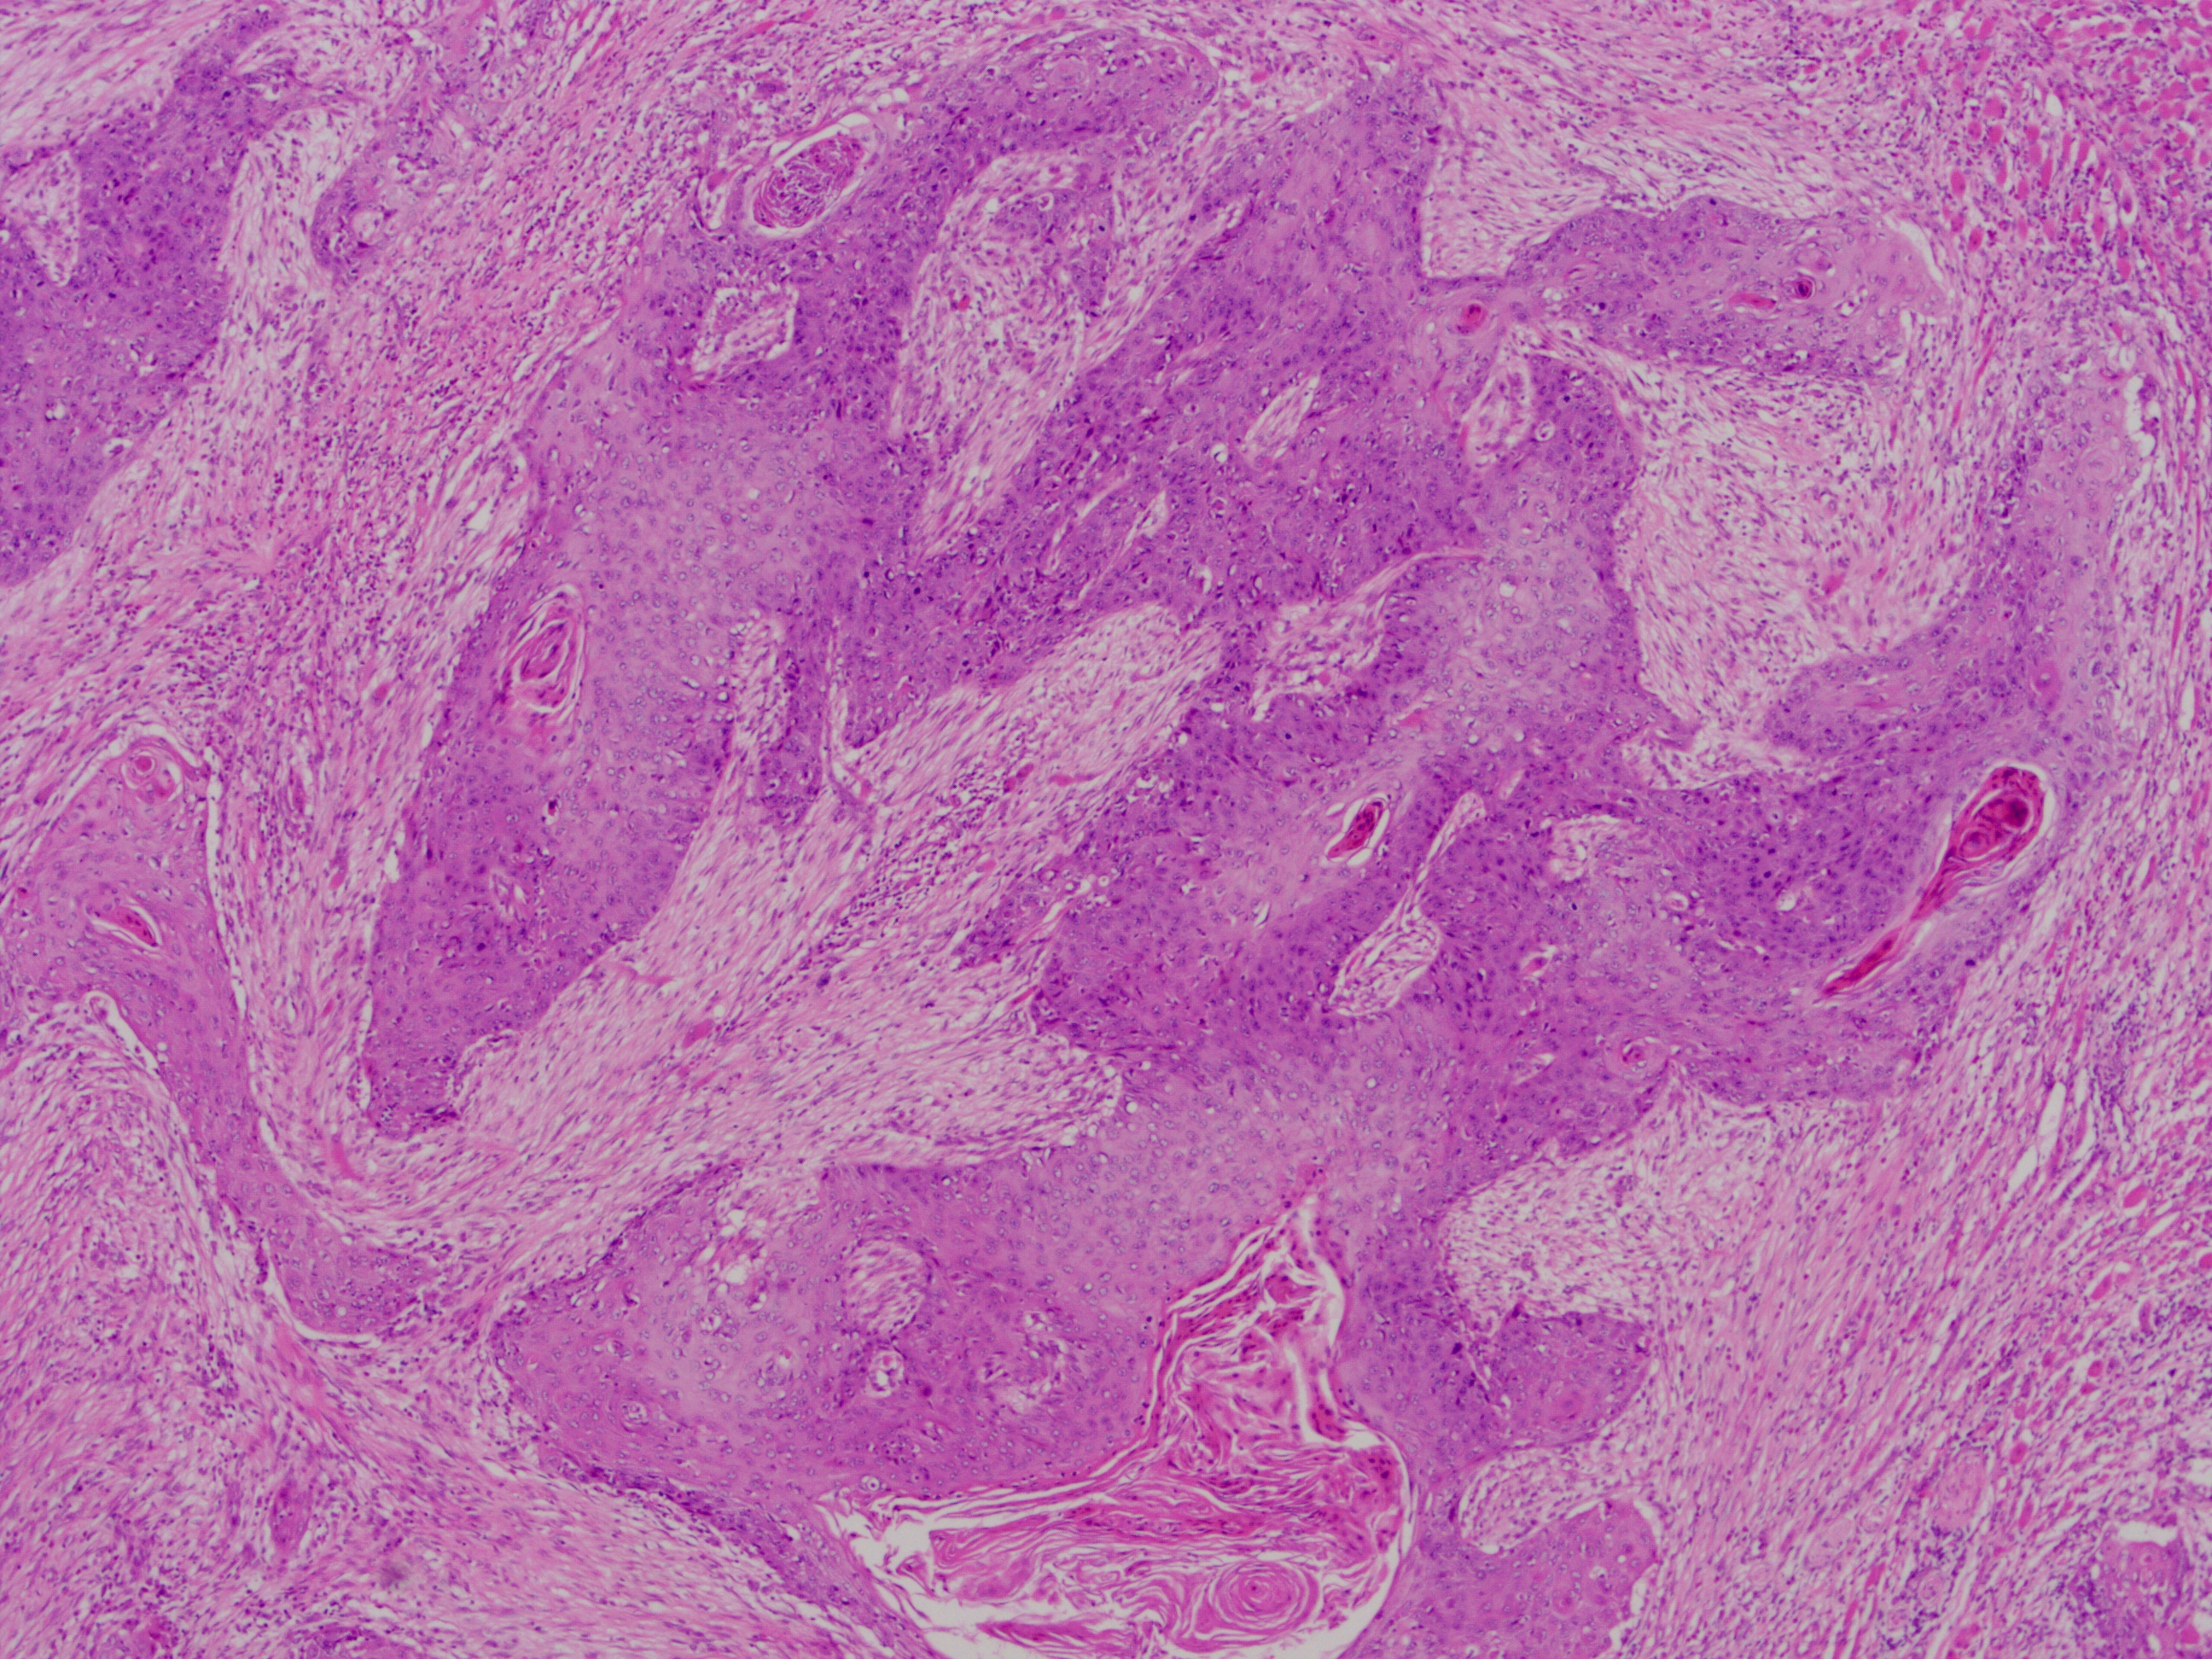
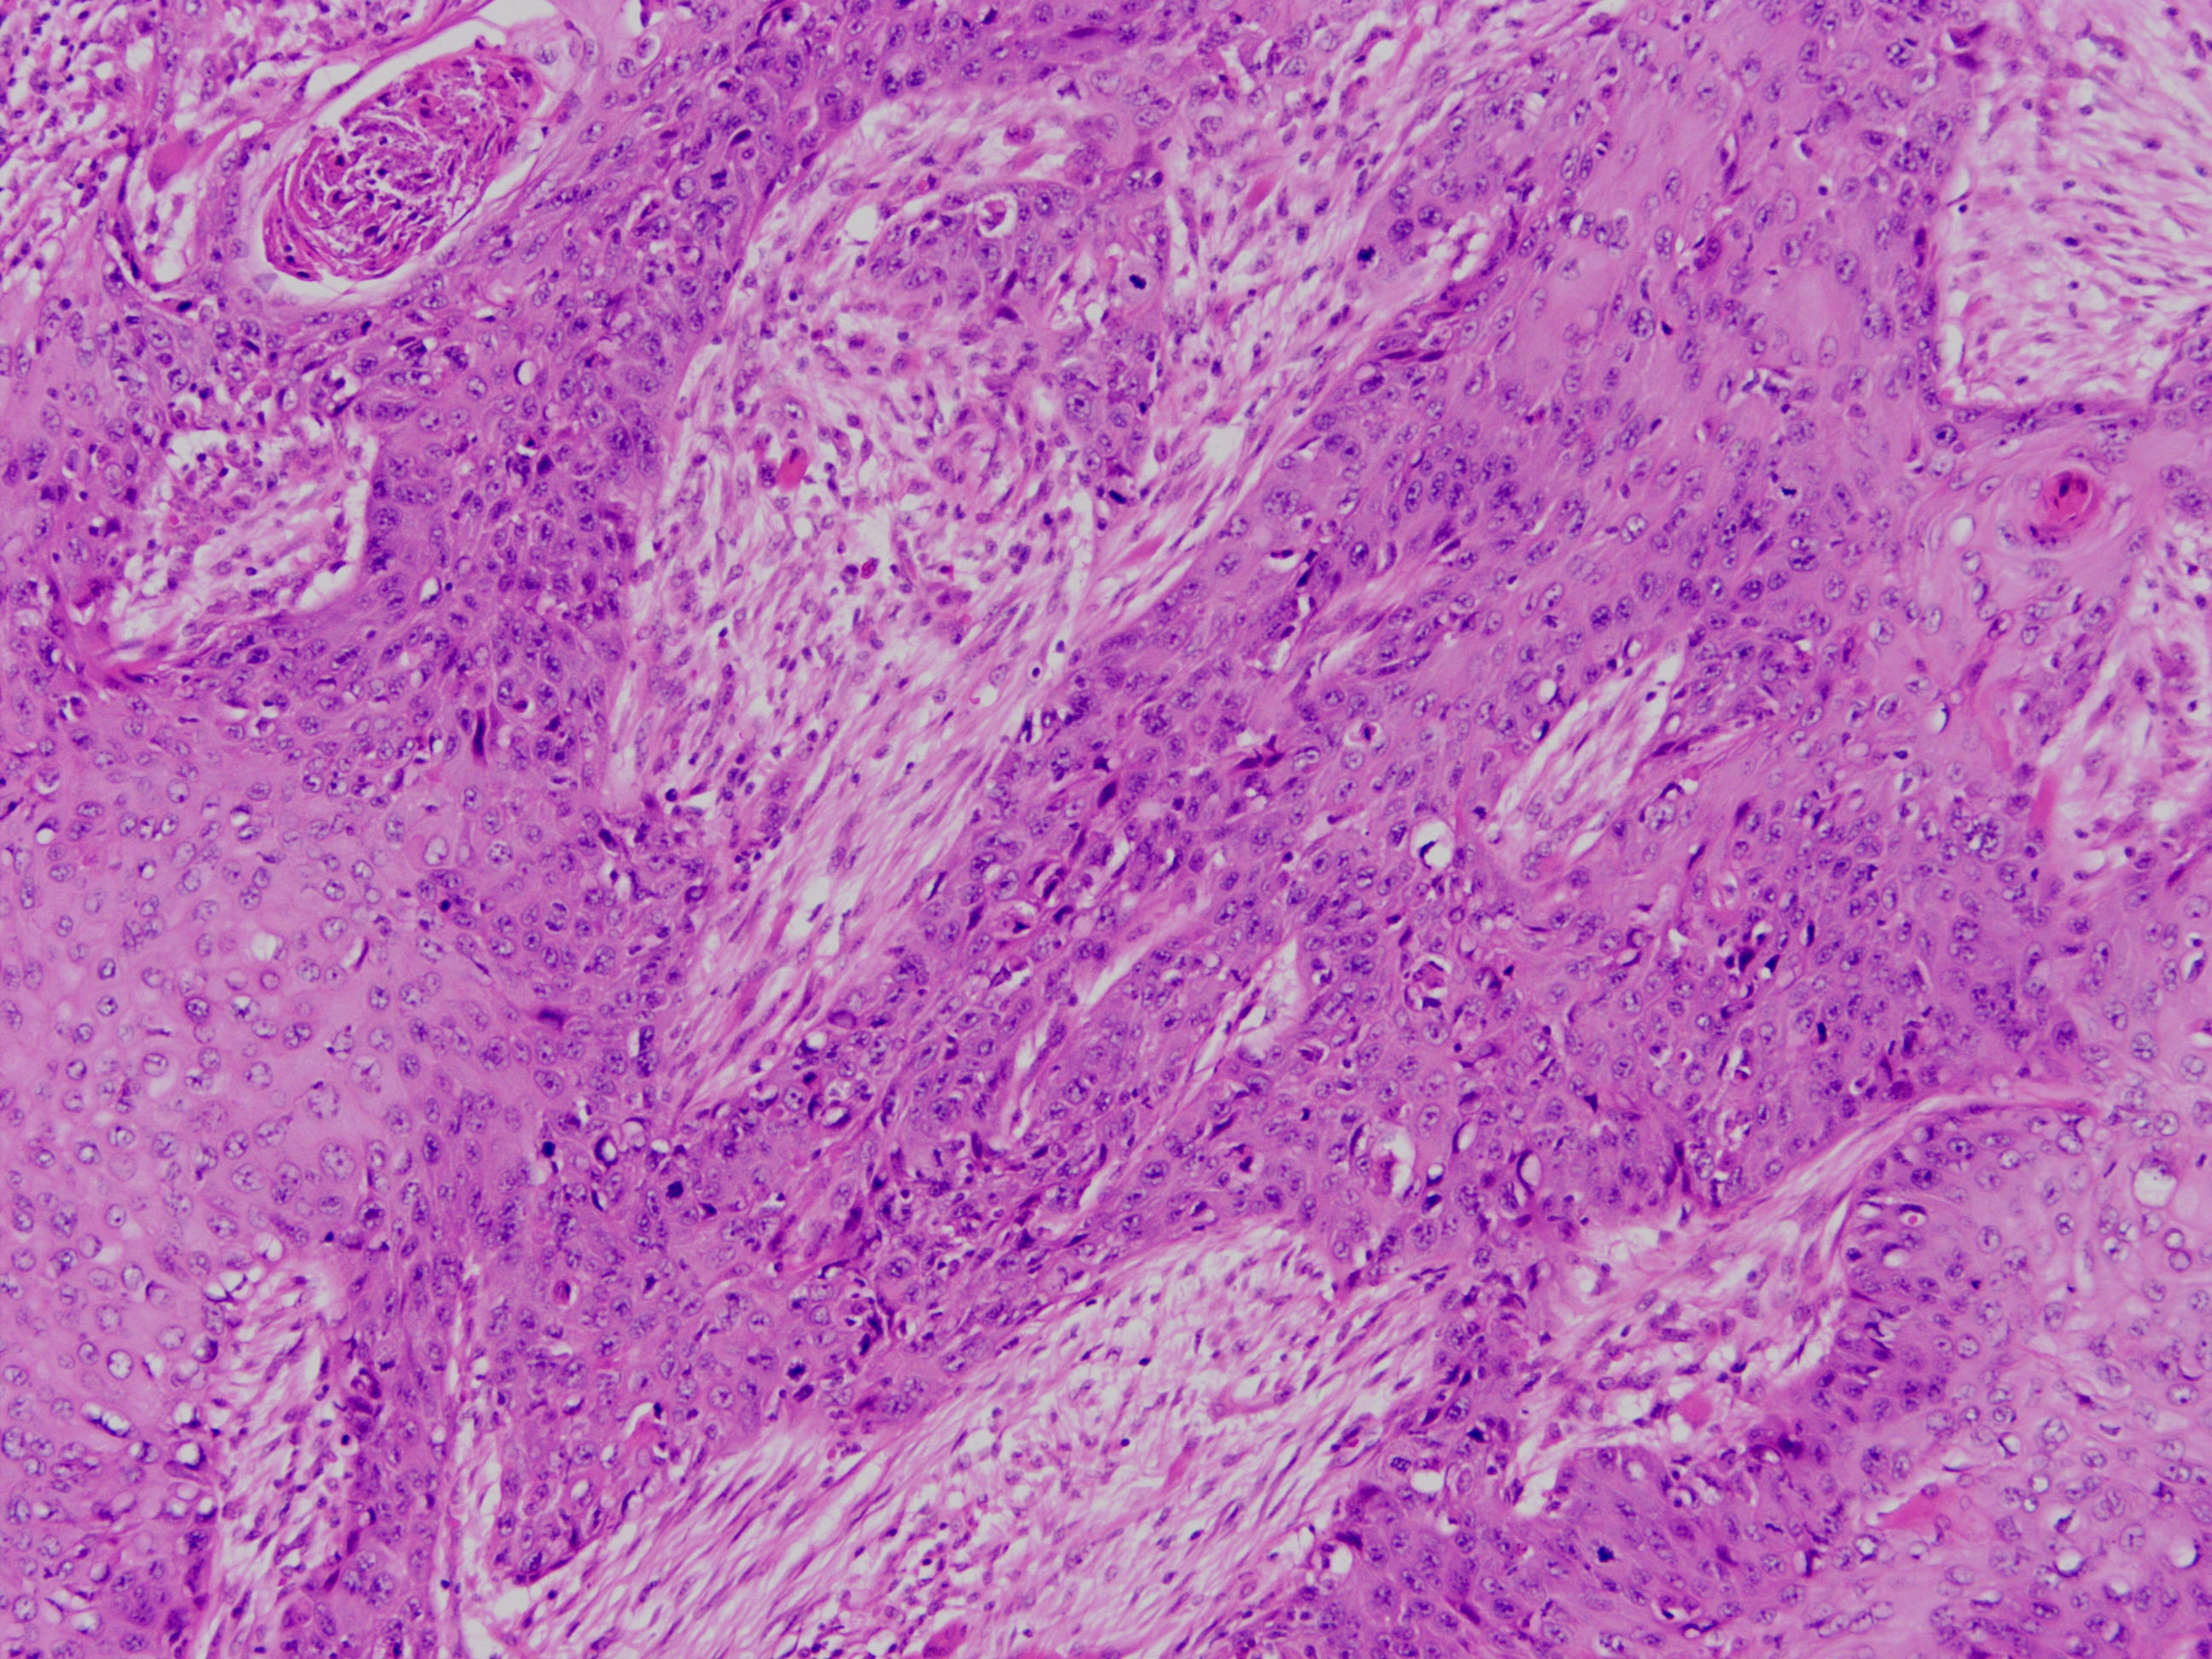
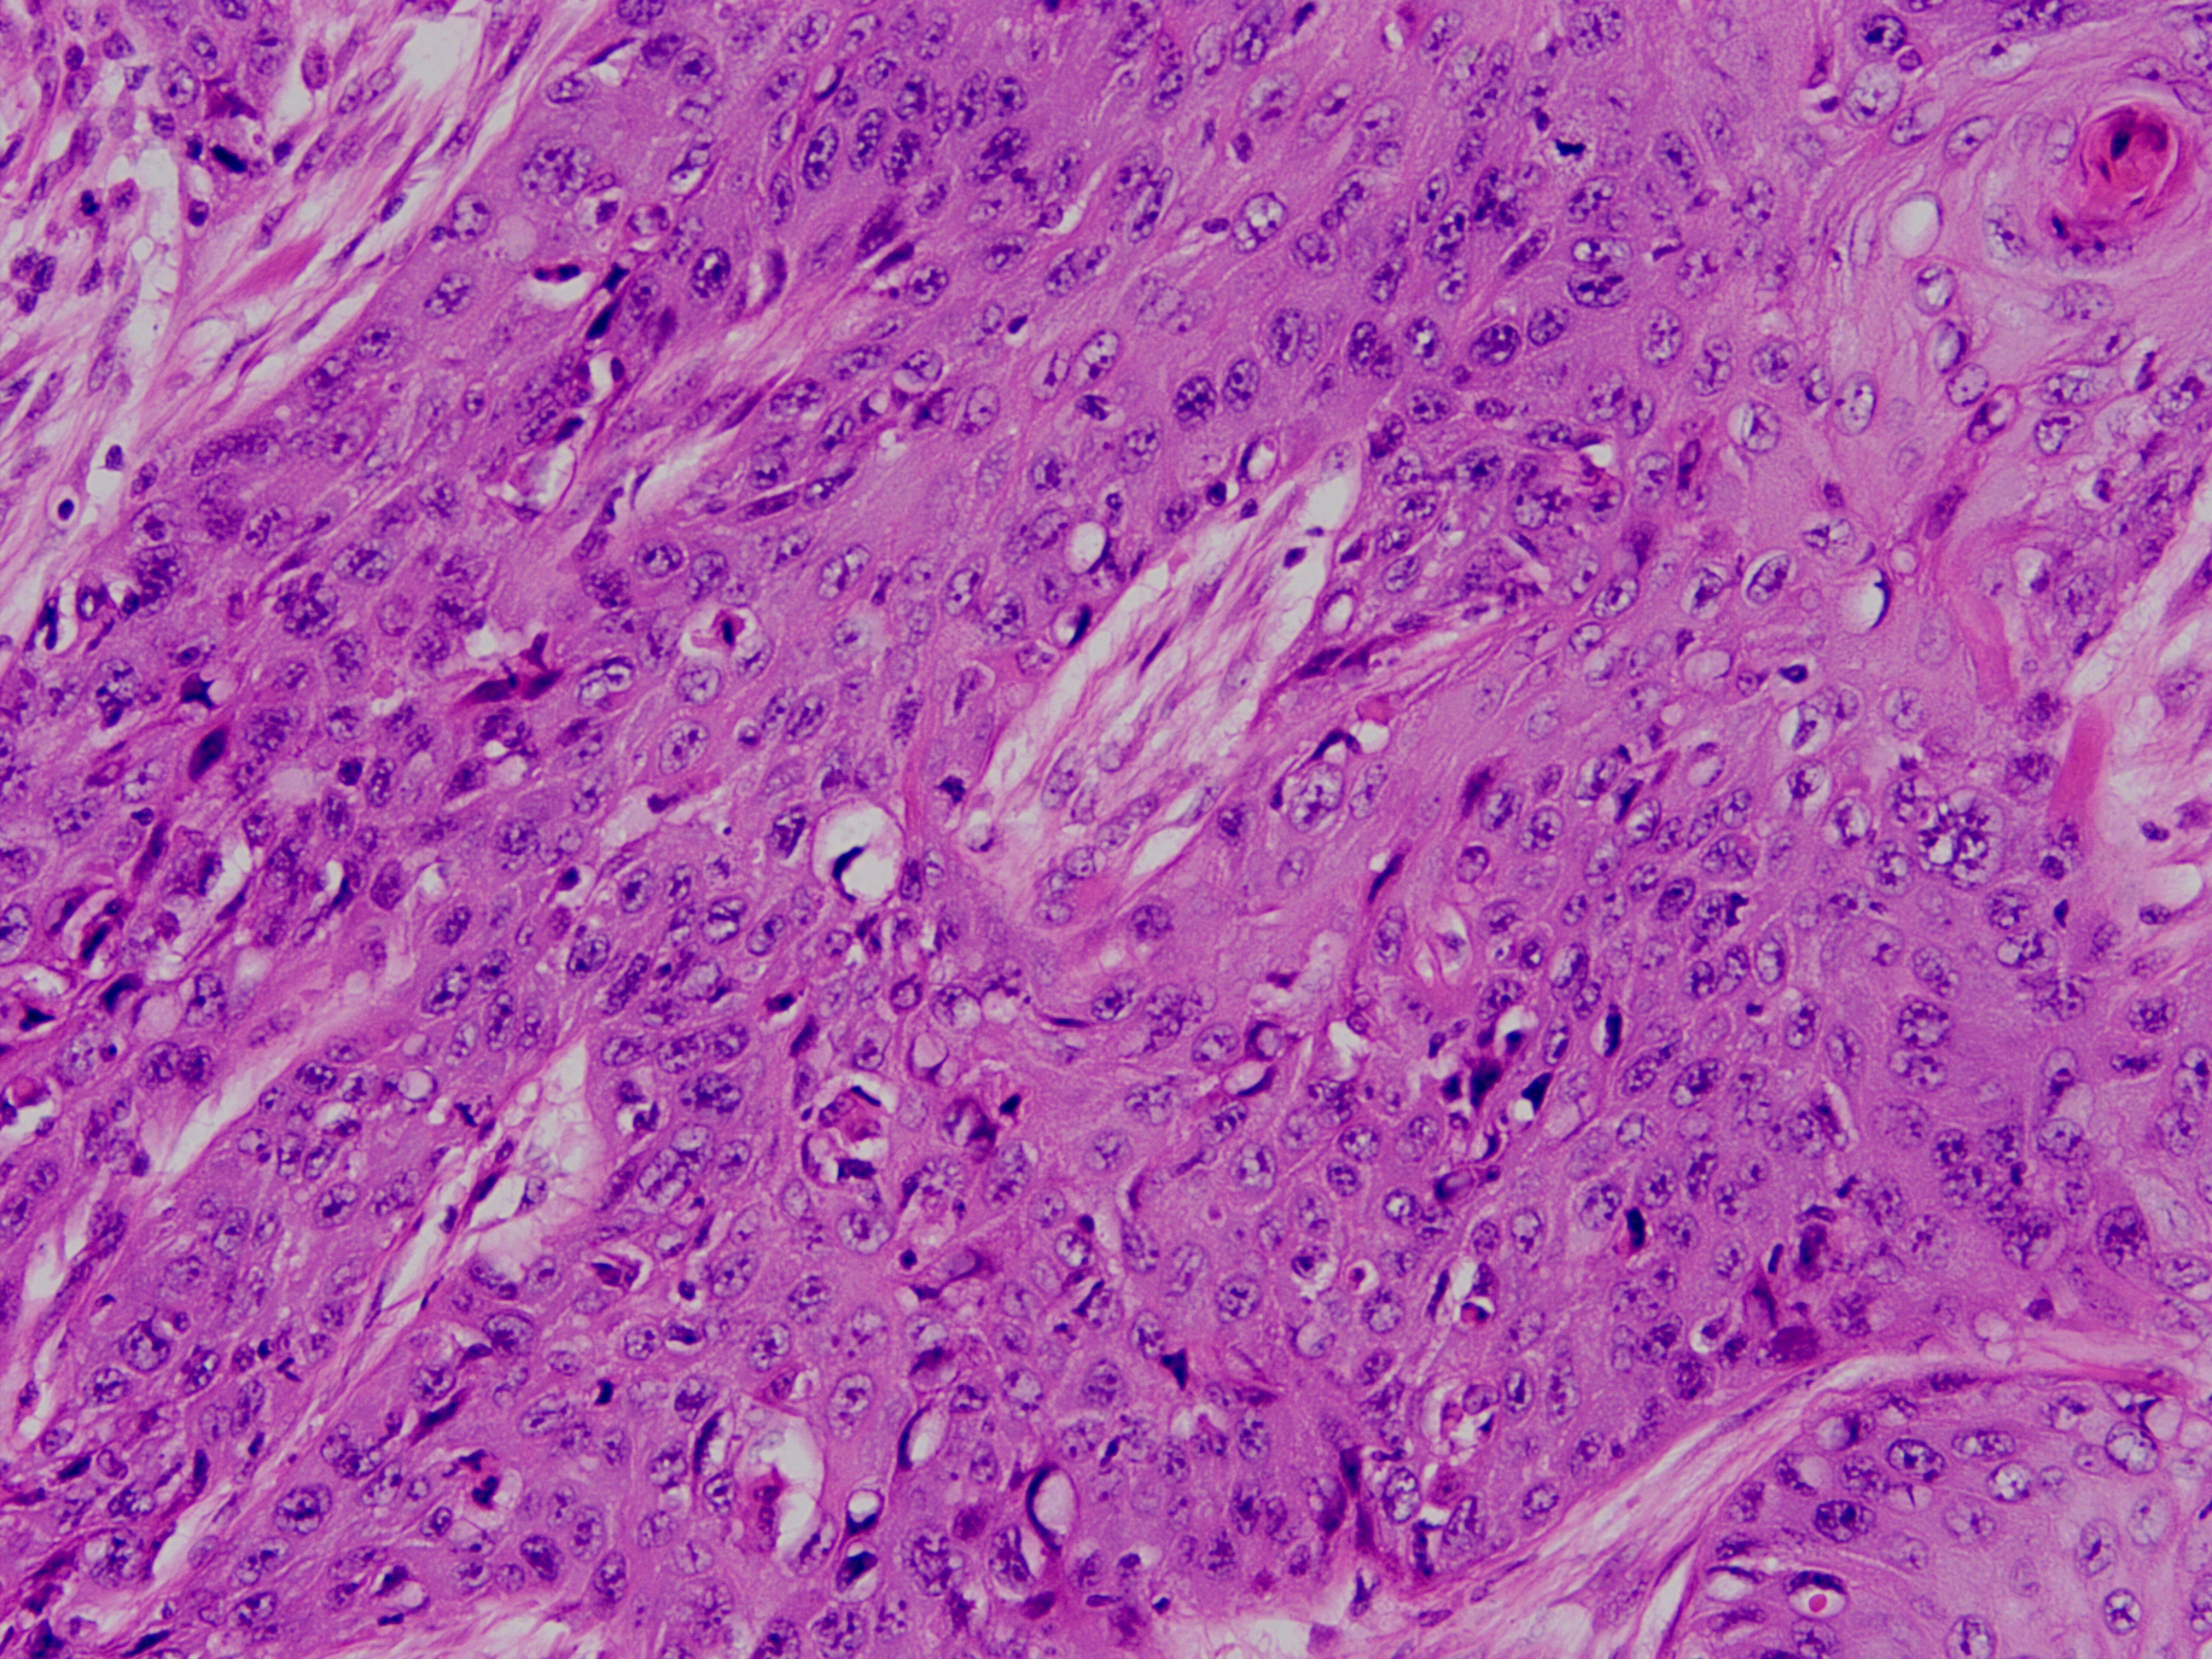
H&E section from the gingiva or jaw showing the tumor core with objectives of 4×, 10× and 20×, in that order.
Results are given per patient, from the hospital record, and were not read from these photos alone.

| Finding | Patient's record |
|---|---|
| Diagnosis | squamous cell carcinoma |
| Tumor differentiation | well differentiated |
| Intravascular tumor emboli | none recorded |
| Perineural invasion | none recorded |
| Lymph node metastasis | none recorded |
| Surgical margin | negative |